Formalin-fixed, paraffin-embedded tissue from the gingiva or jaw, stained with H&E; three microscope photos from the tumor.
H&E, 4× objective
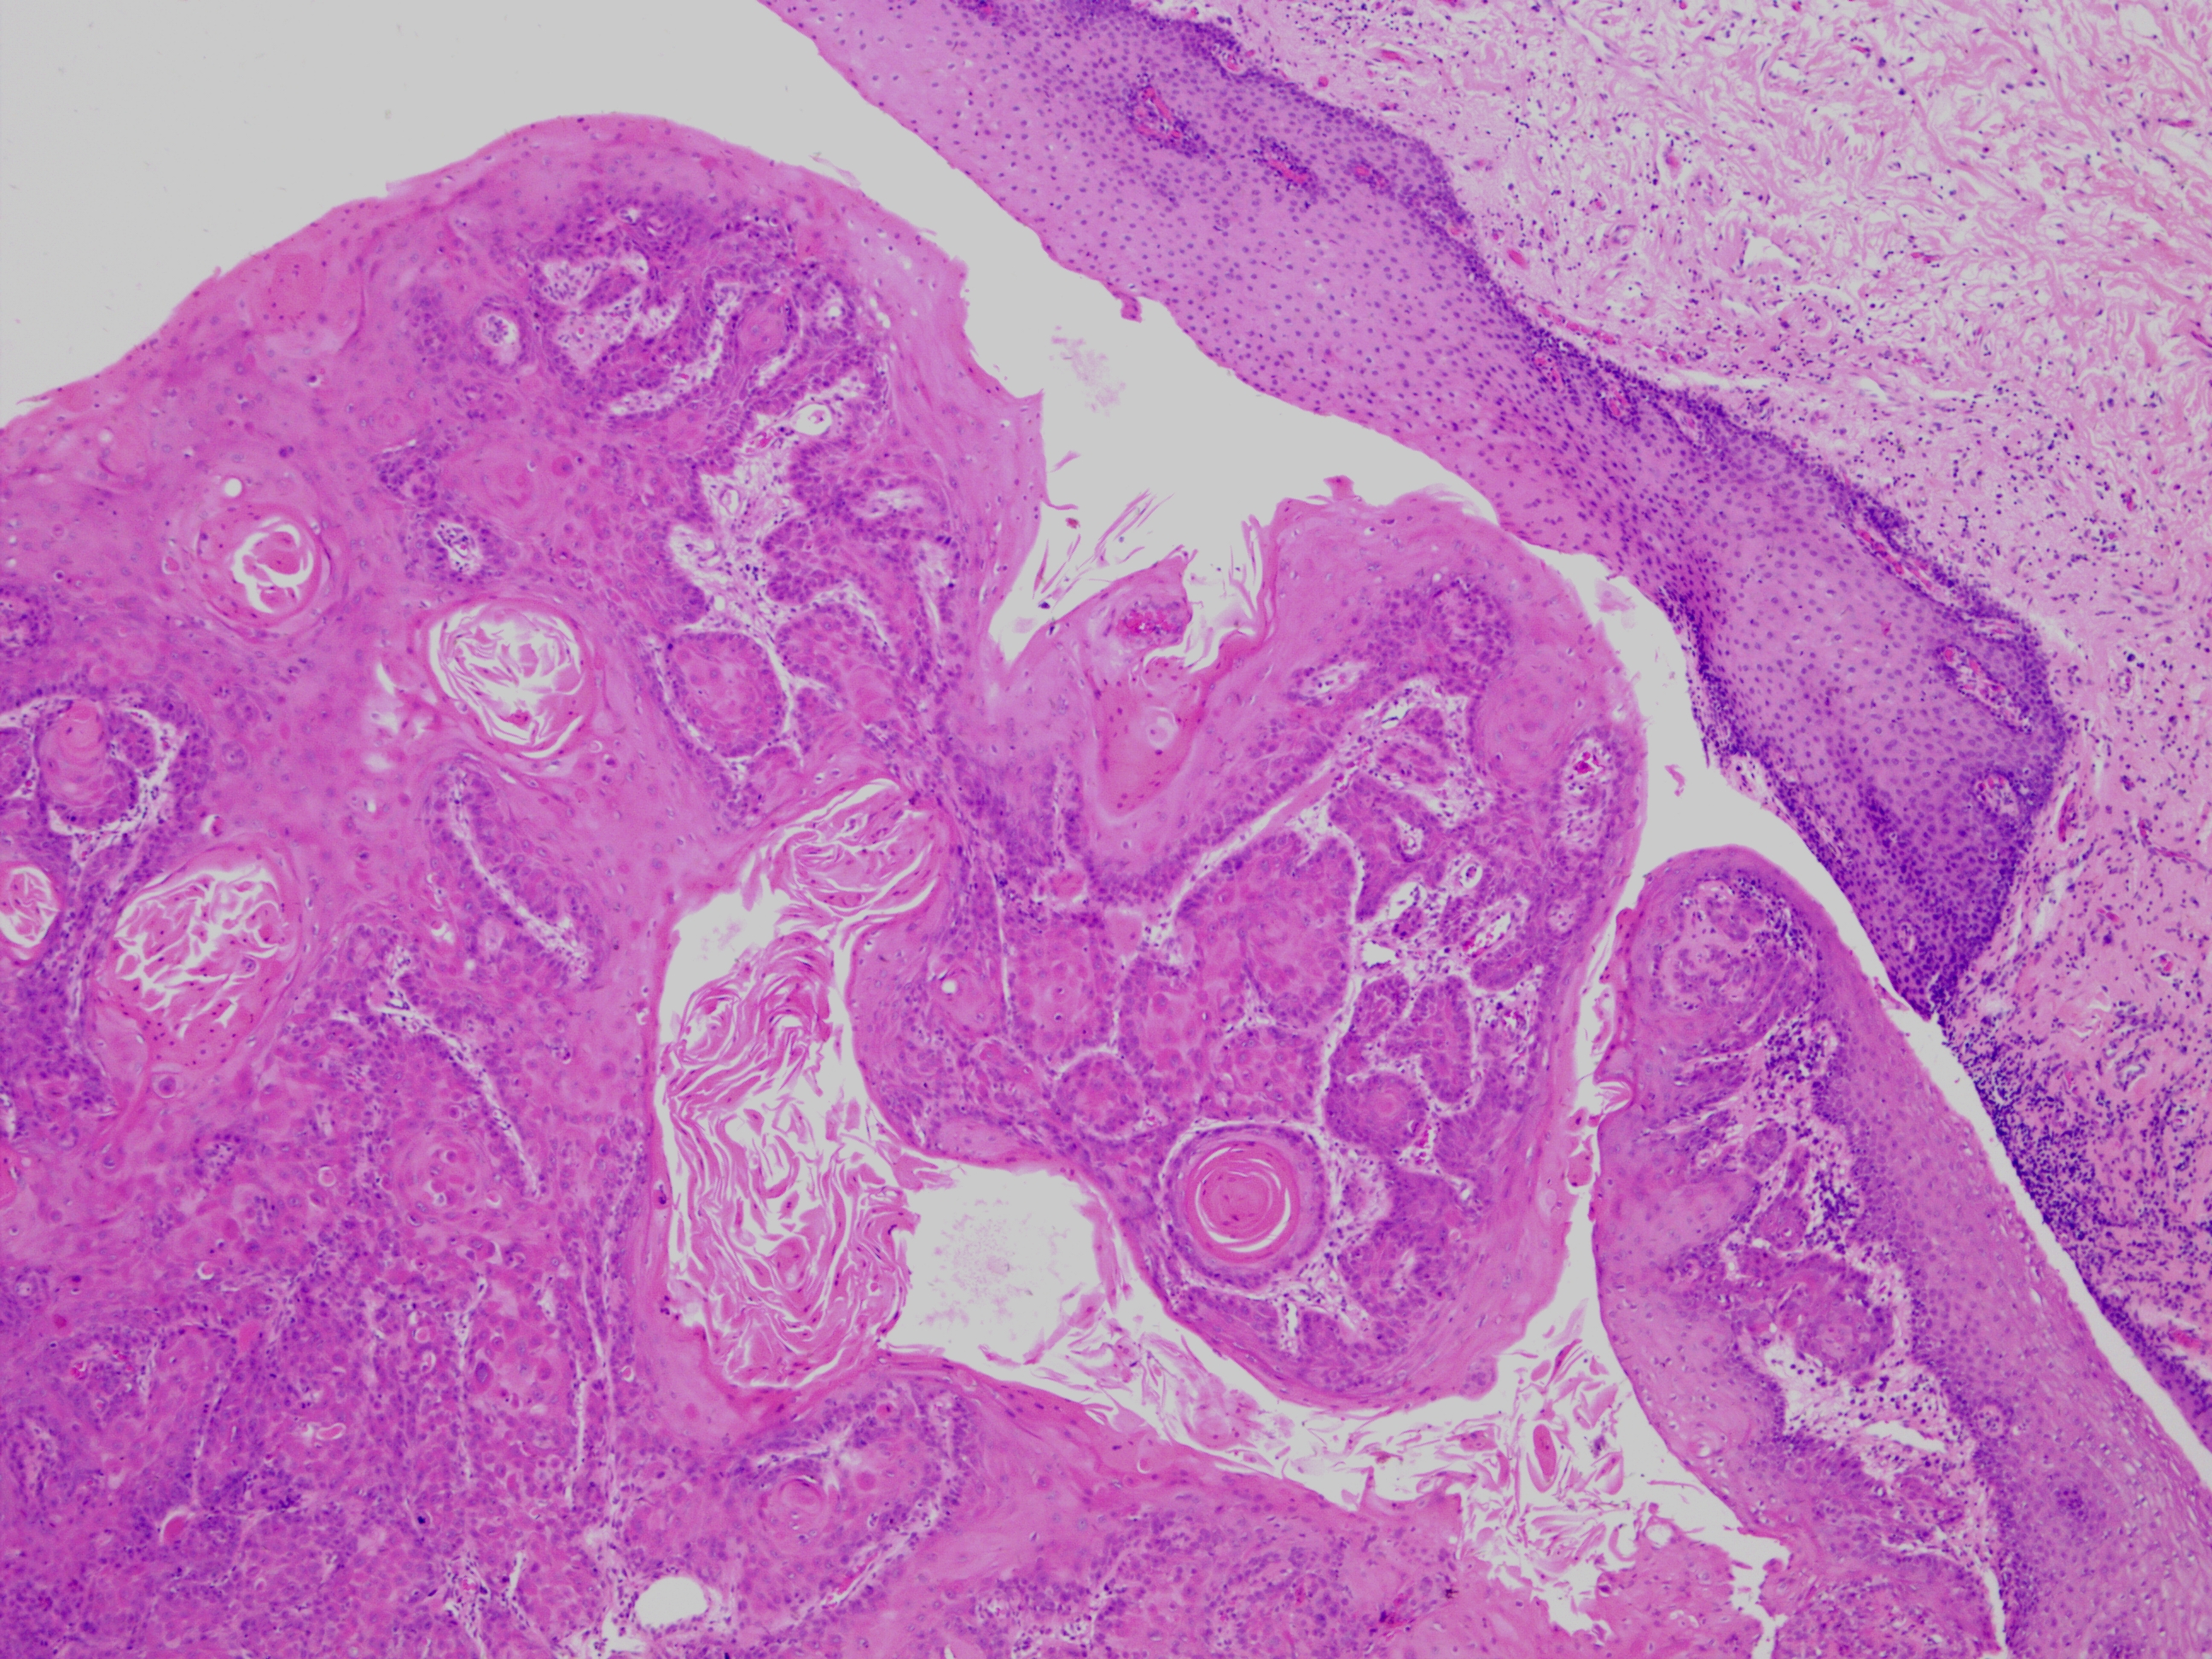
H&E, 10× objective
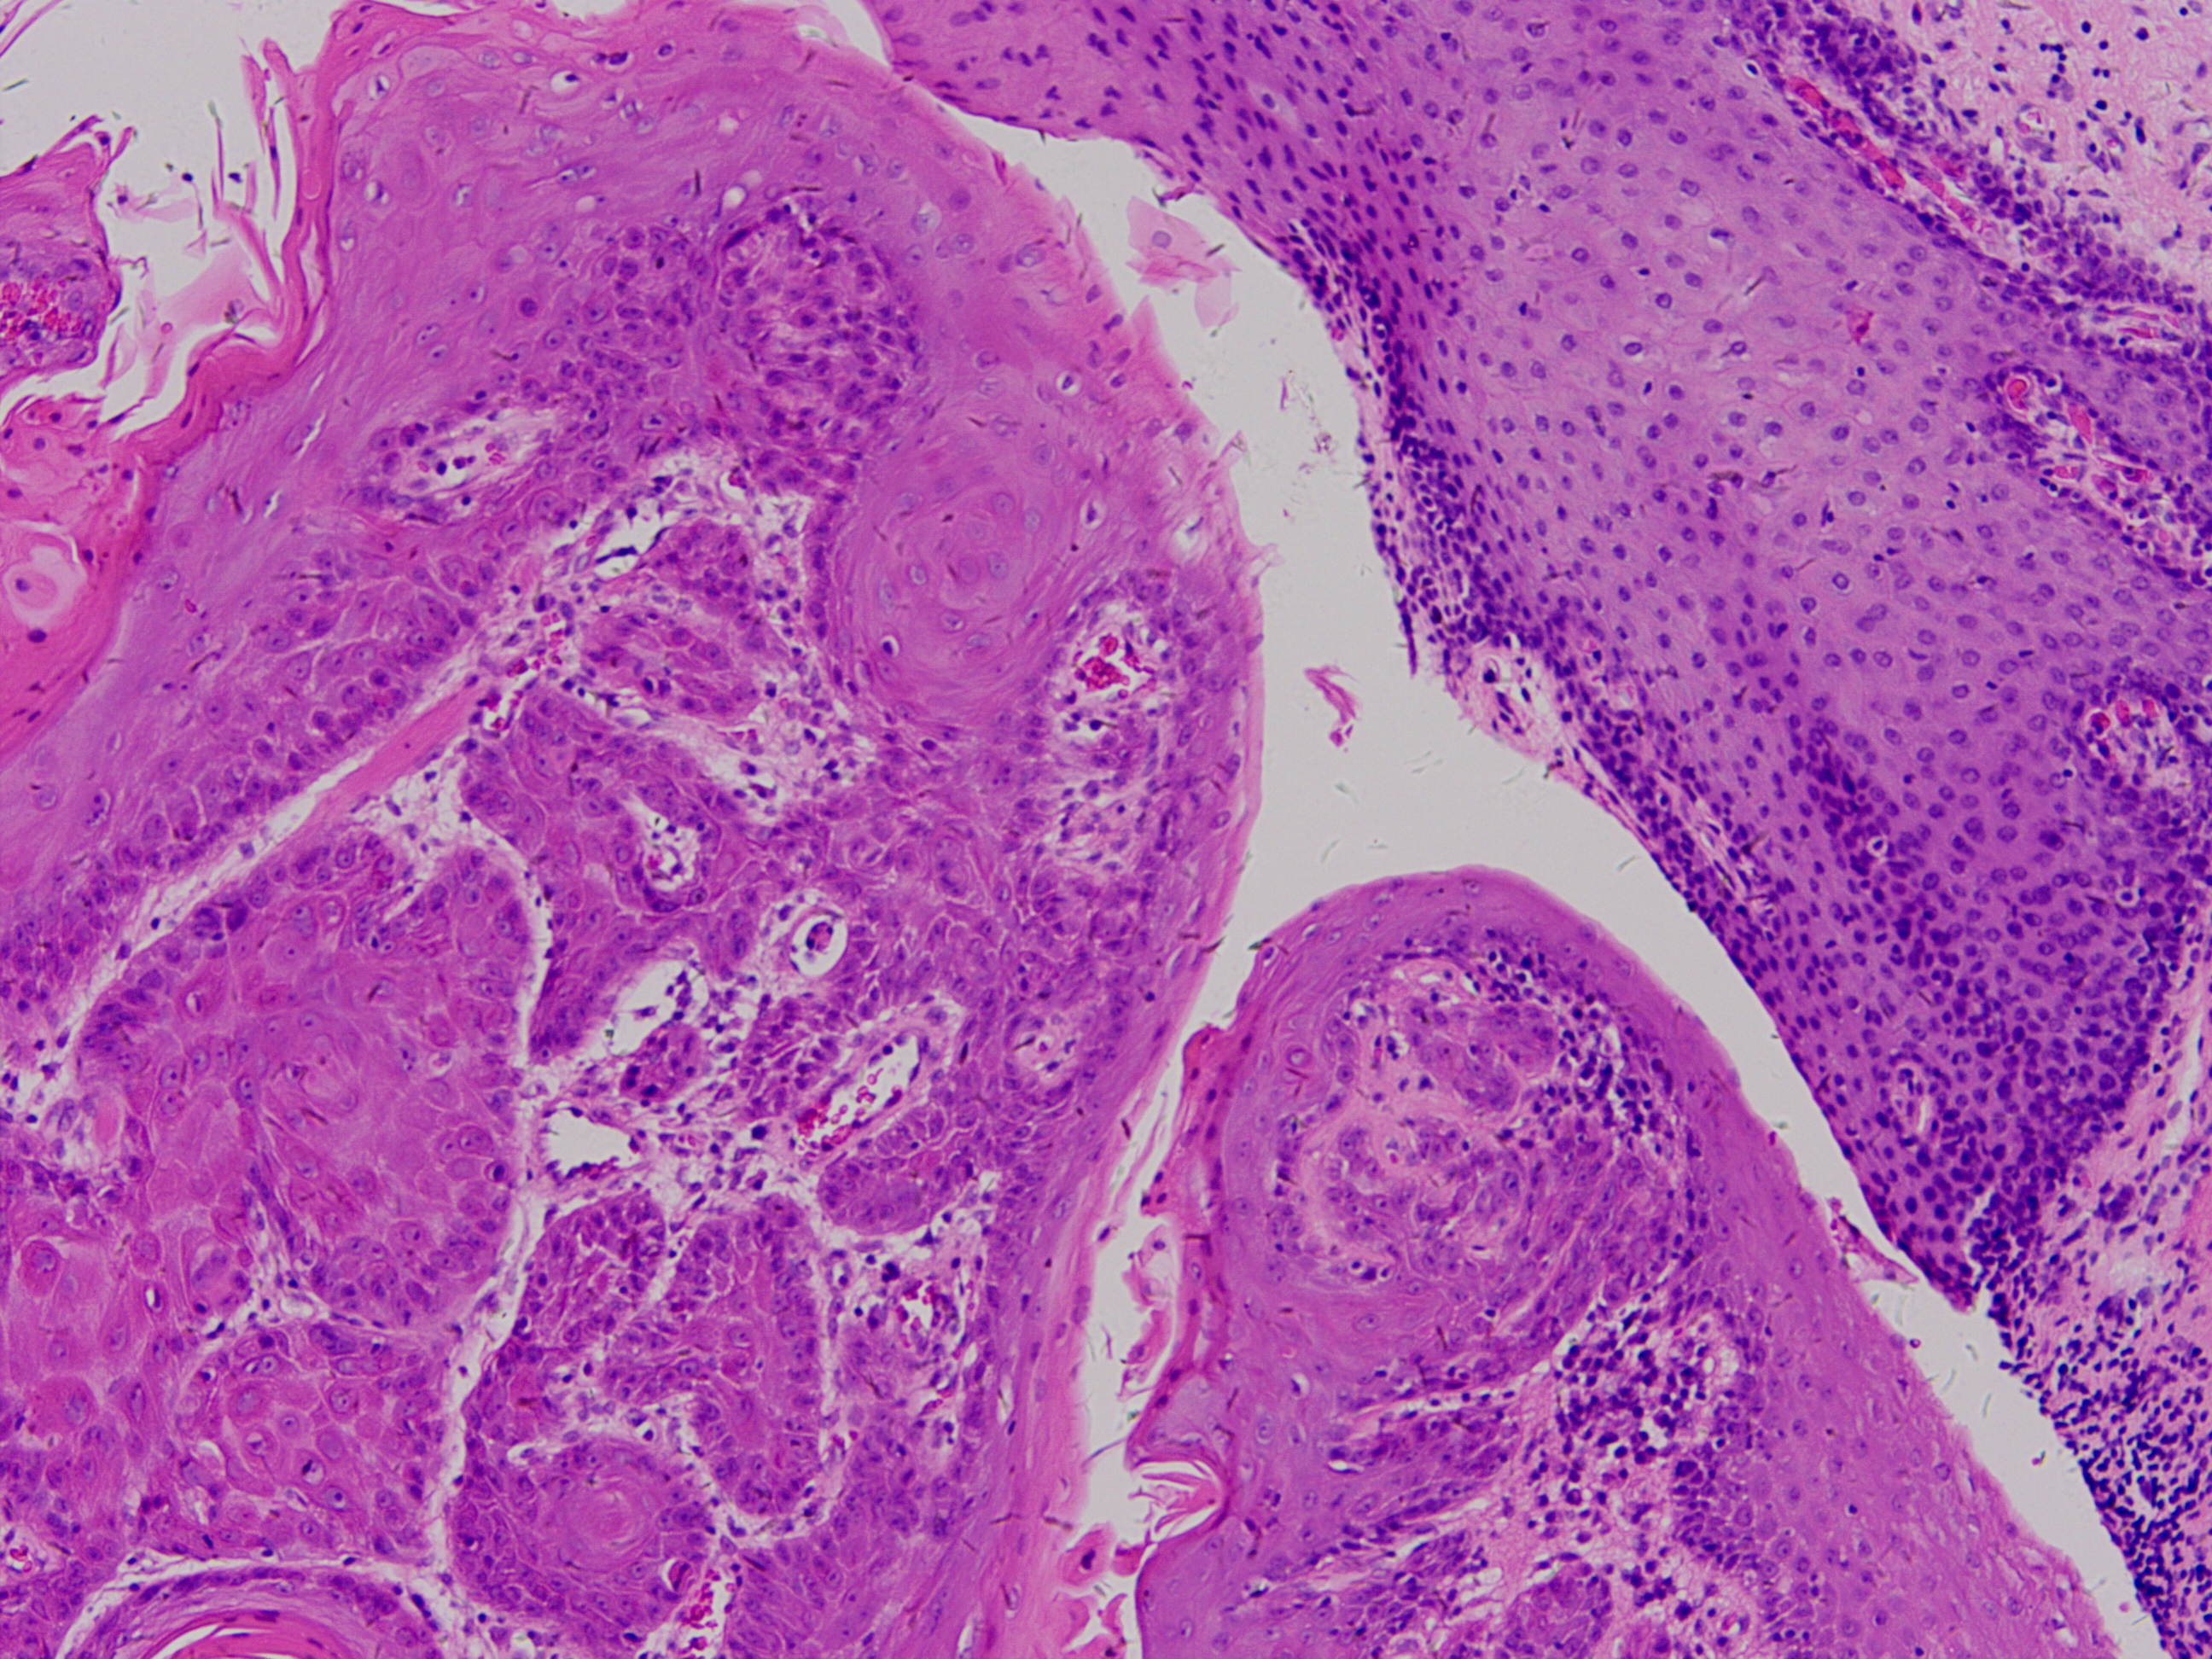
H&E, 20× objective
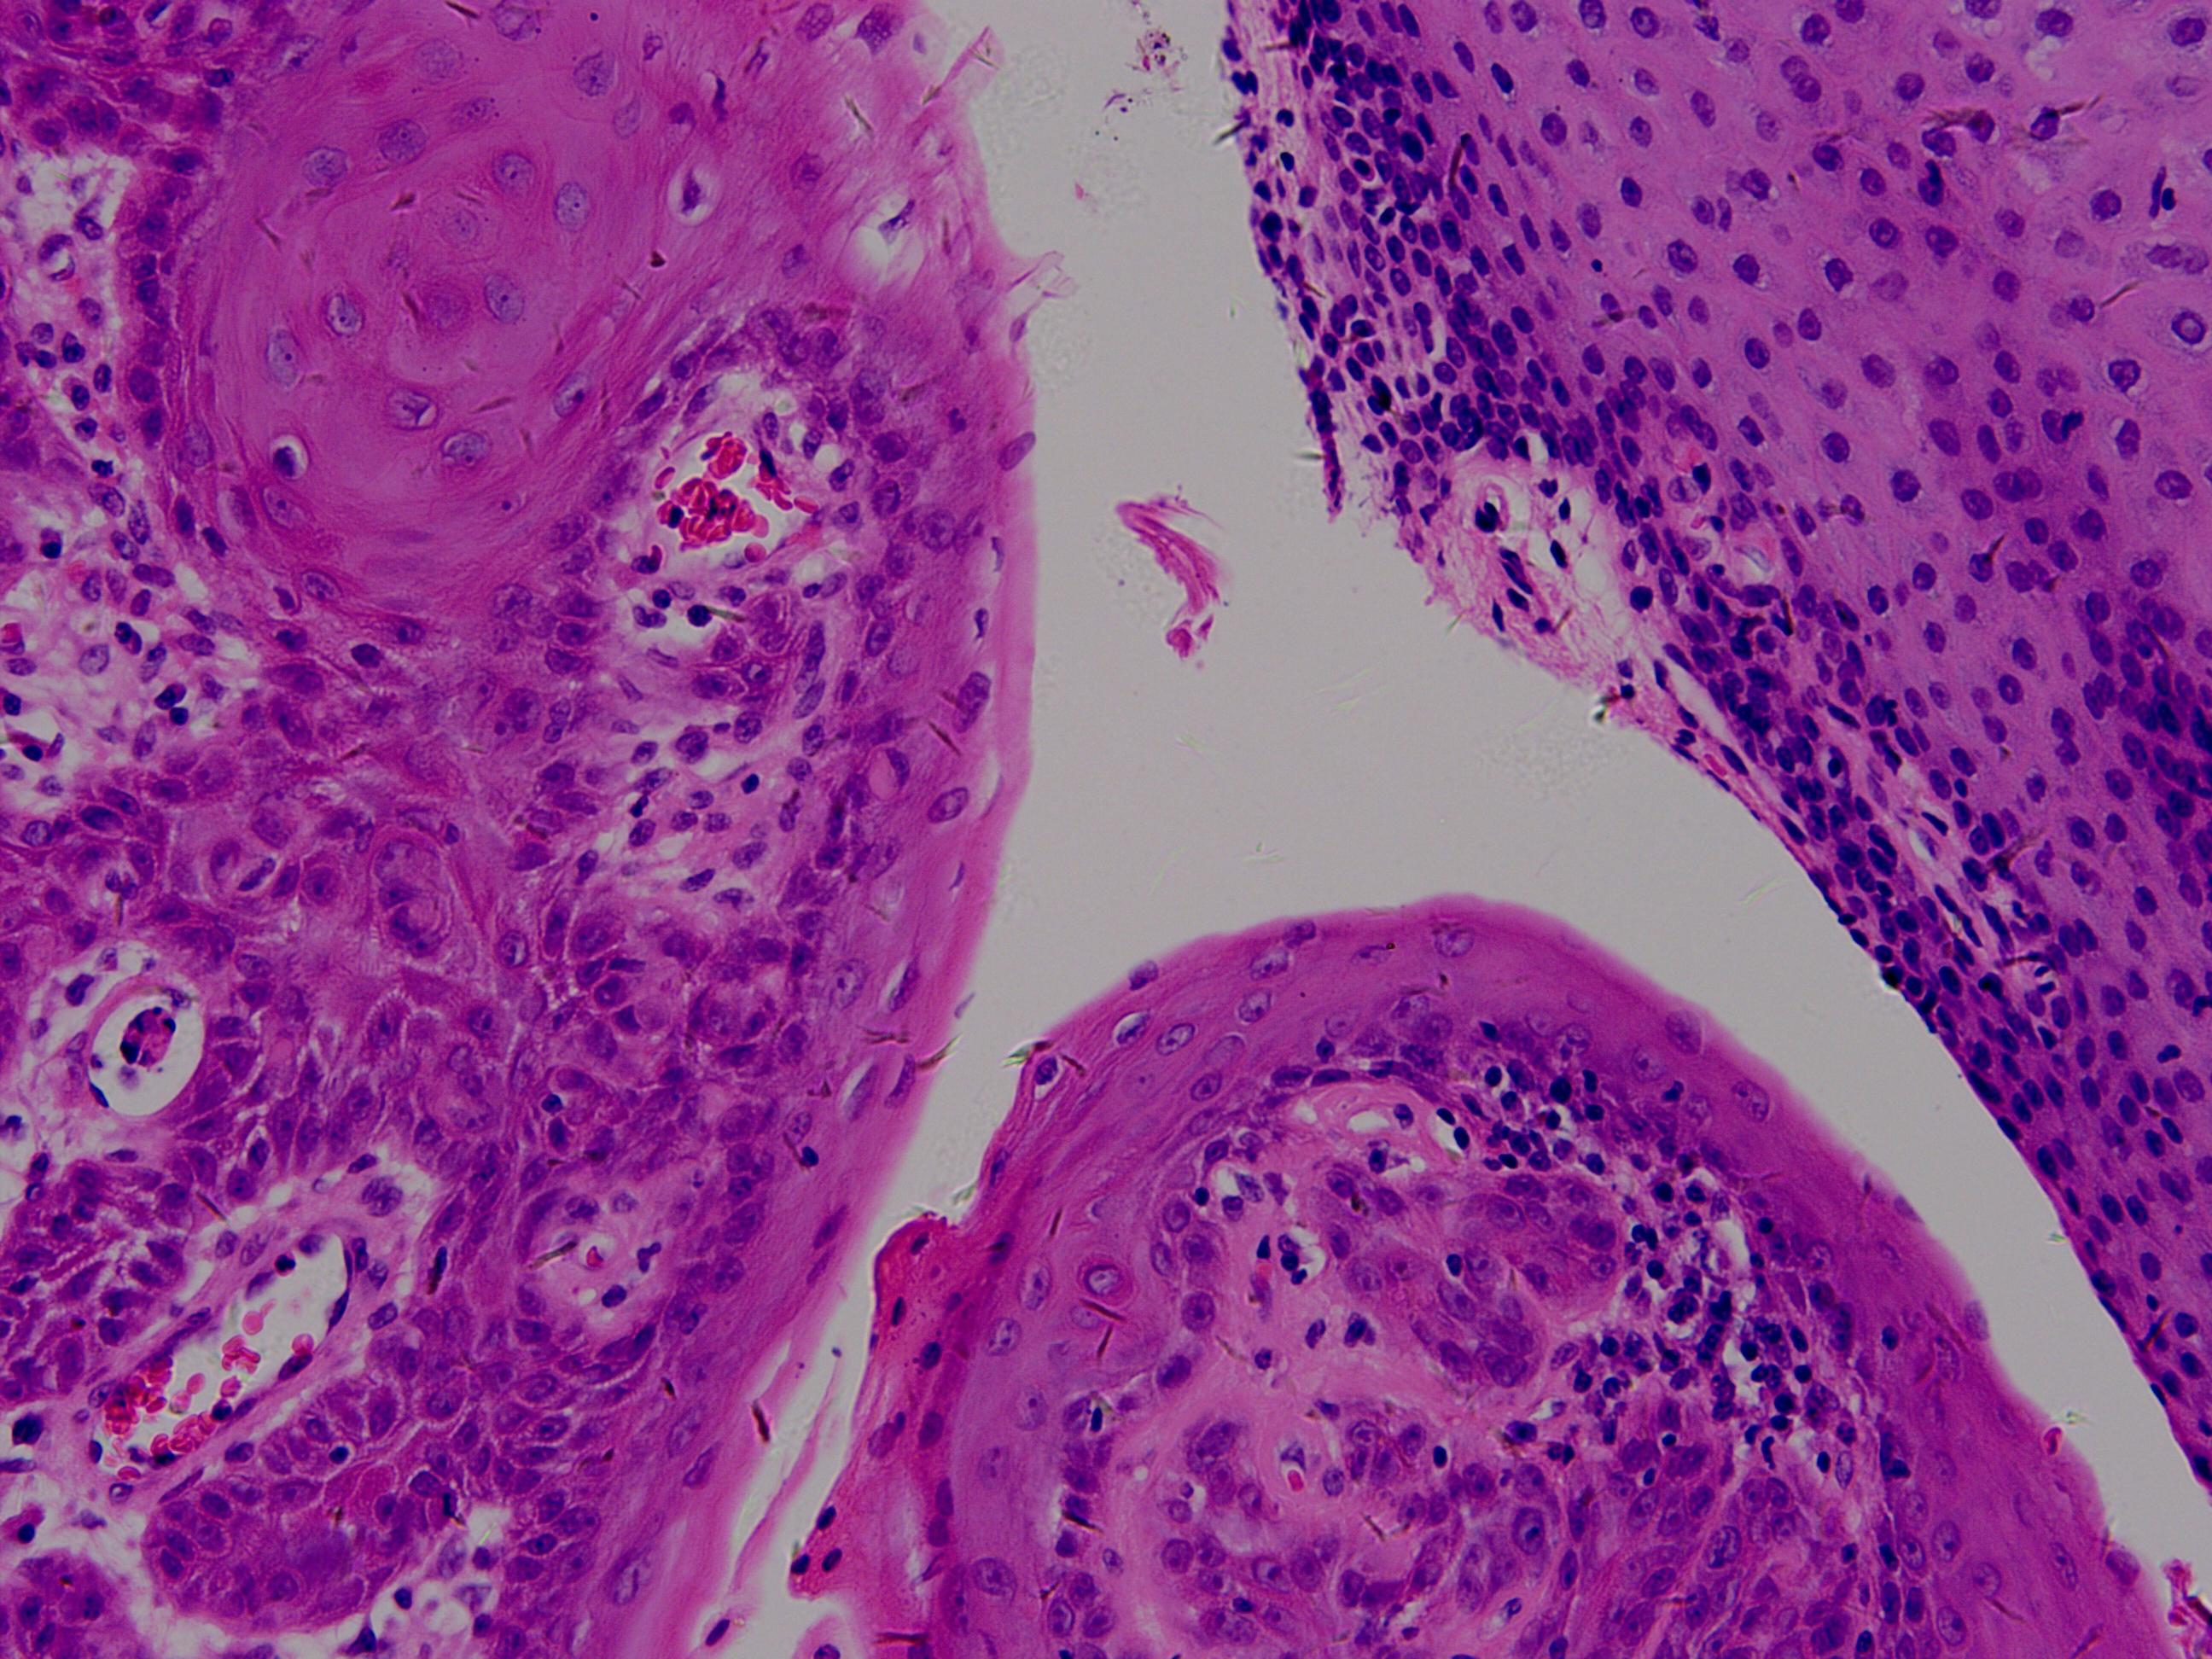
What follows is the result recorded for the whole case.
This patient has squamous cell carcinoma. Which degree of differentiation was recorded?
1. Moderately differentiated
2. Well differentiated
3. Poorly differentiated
Well differentiated (option 2).